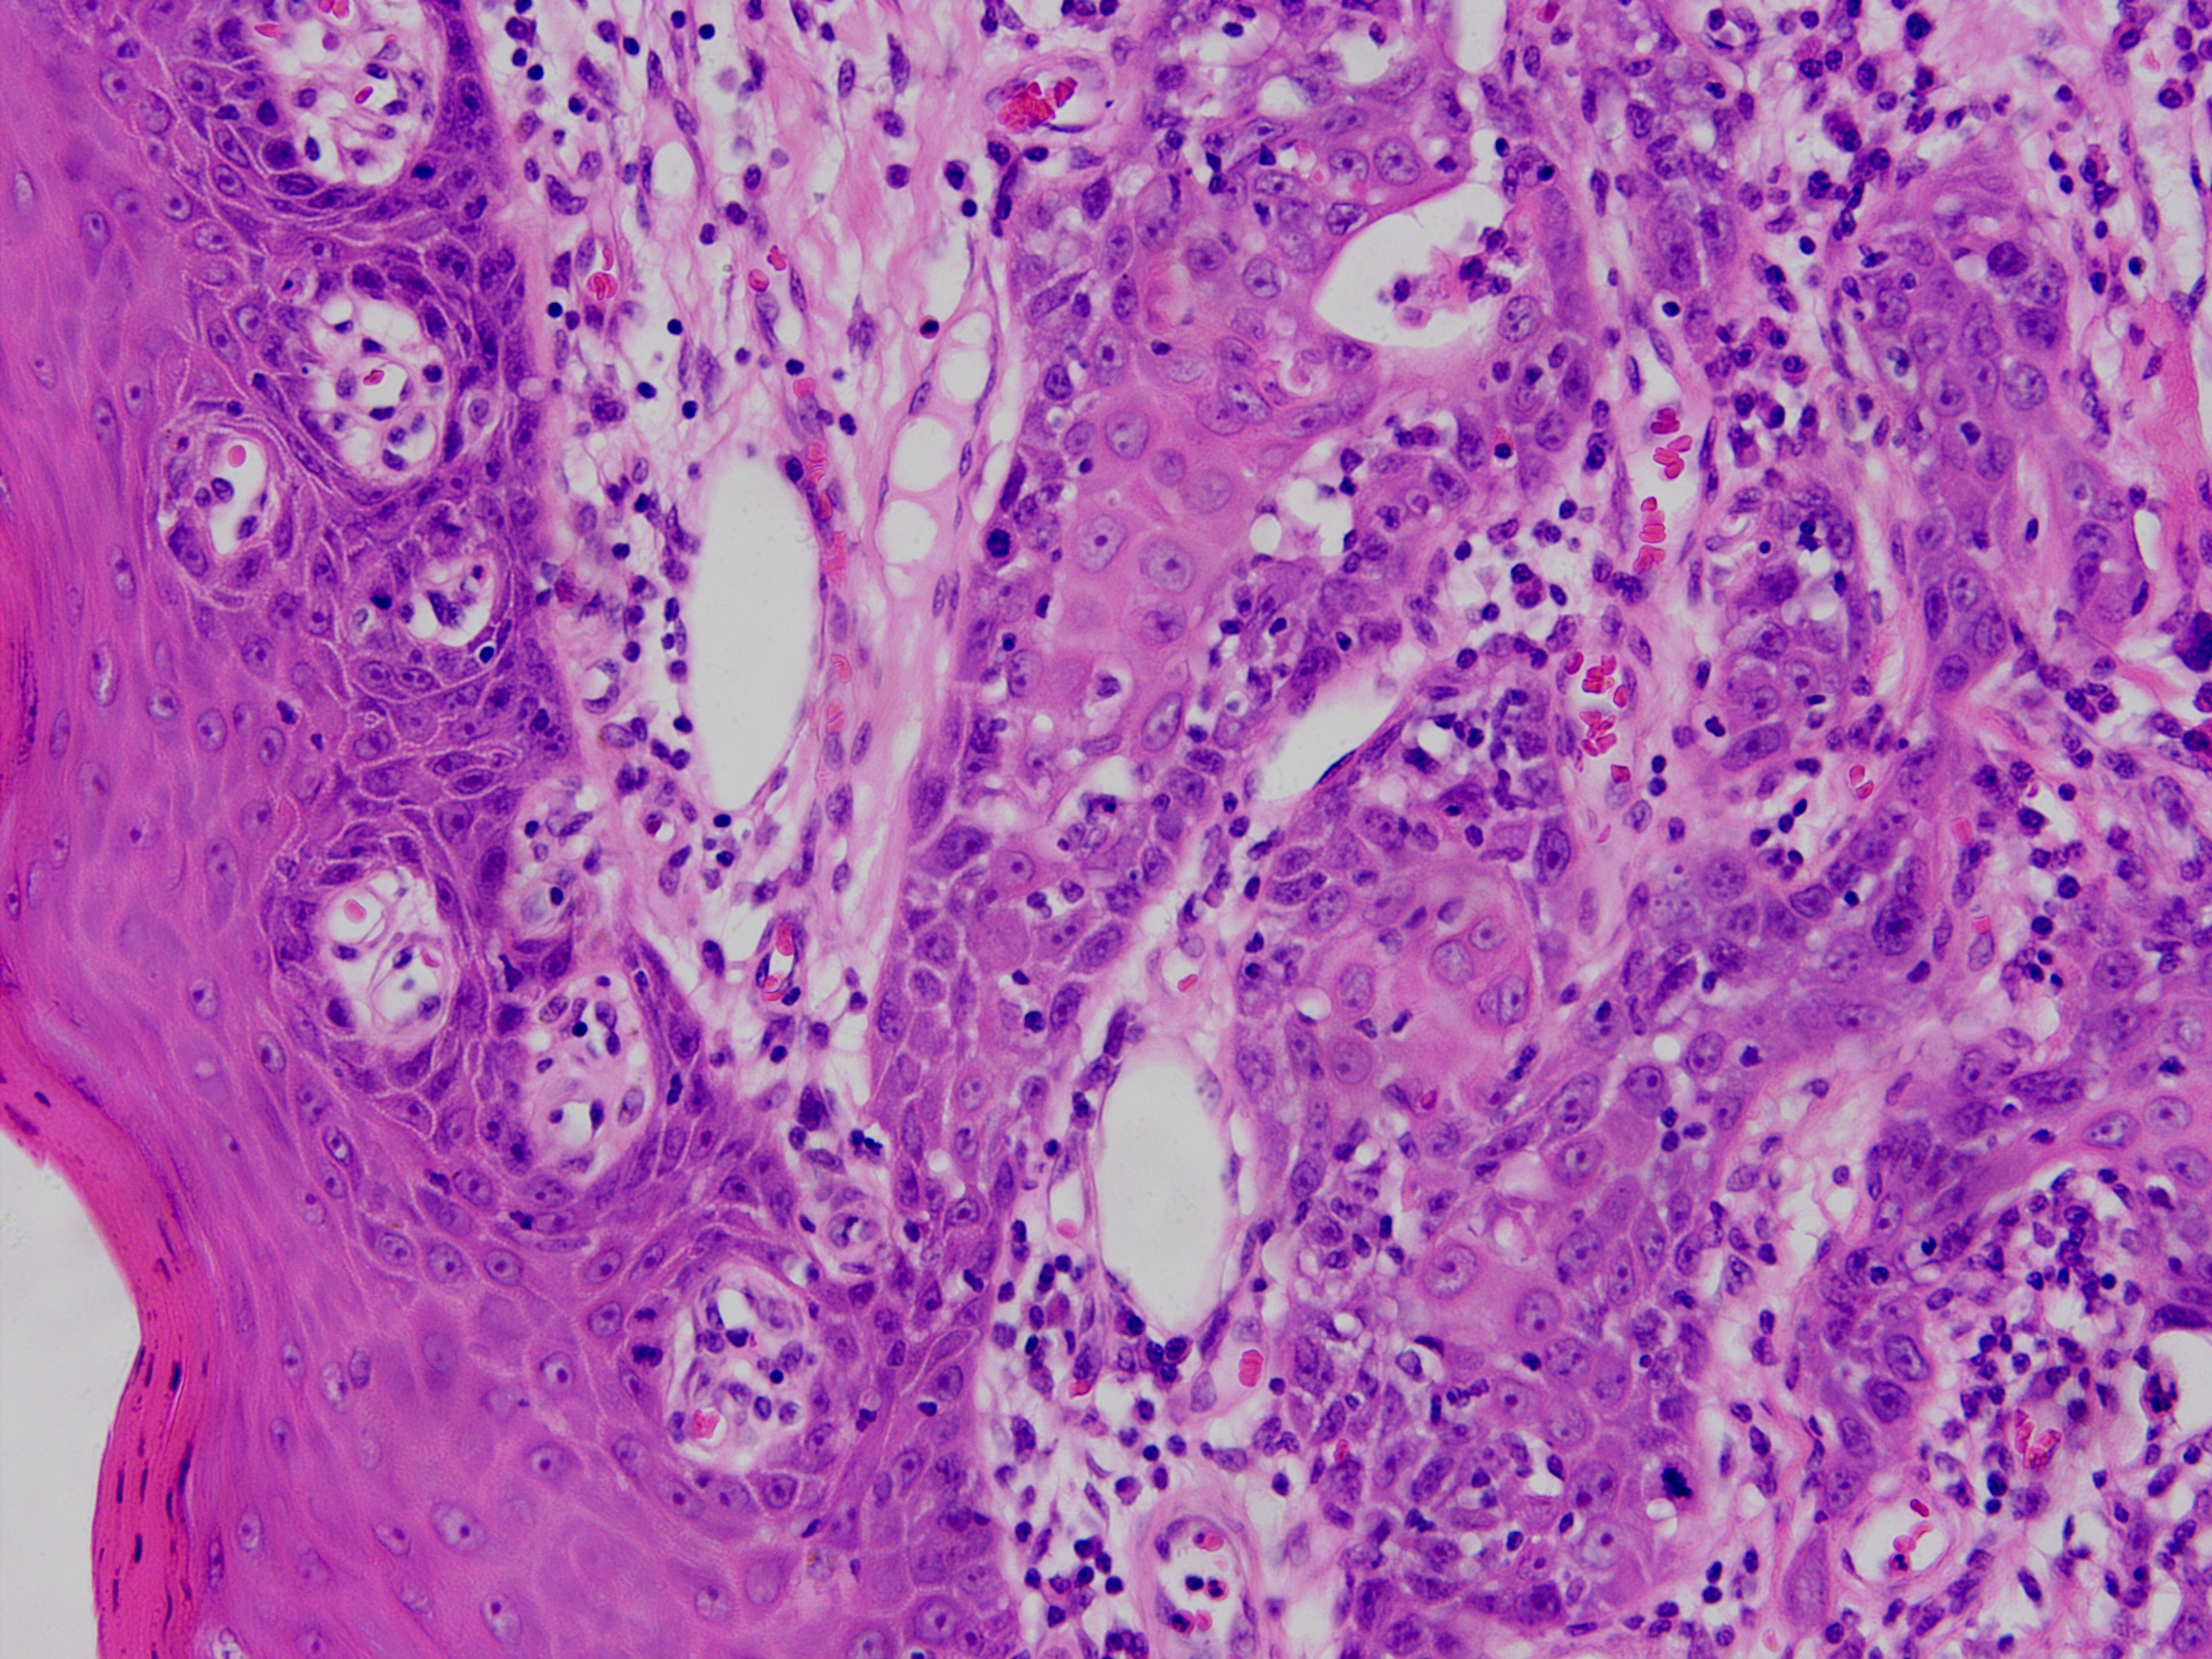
View 1: 20× objective.
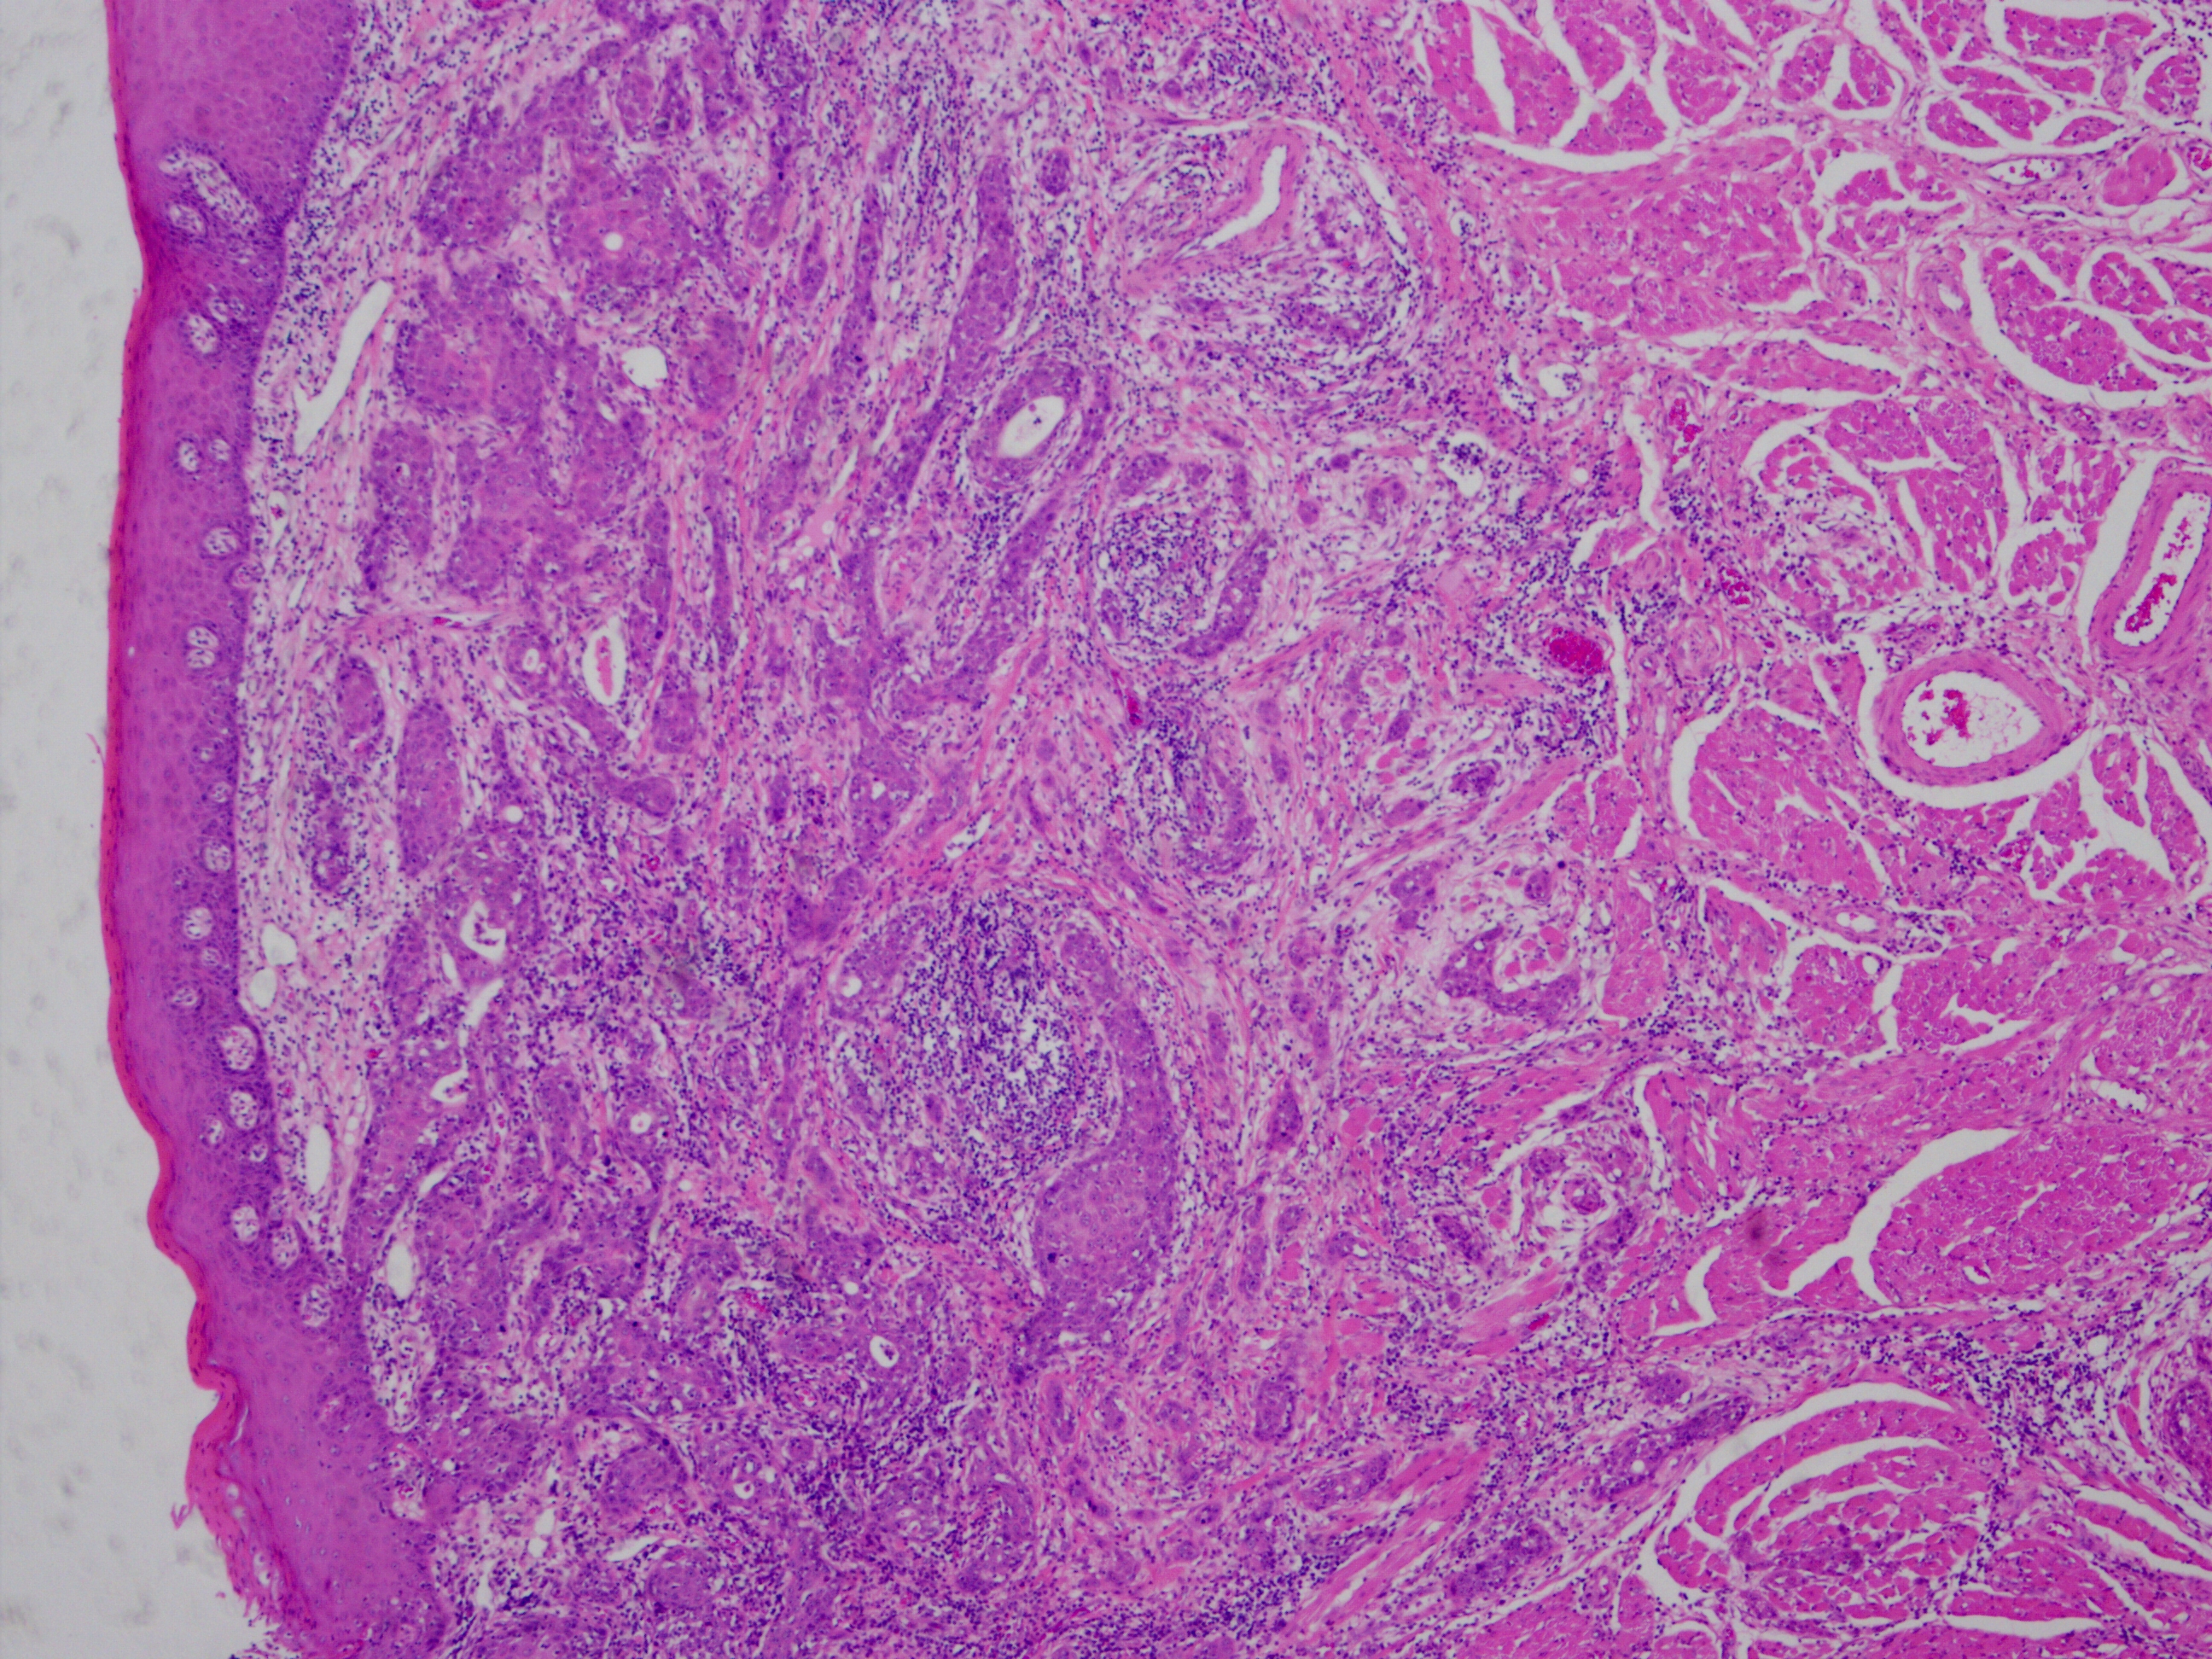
View 2: 4× objective.
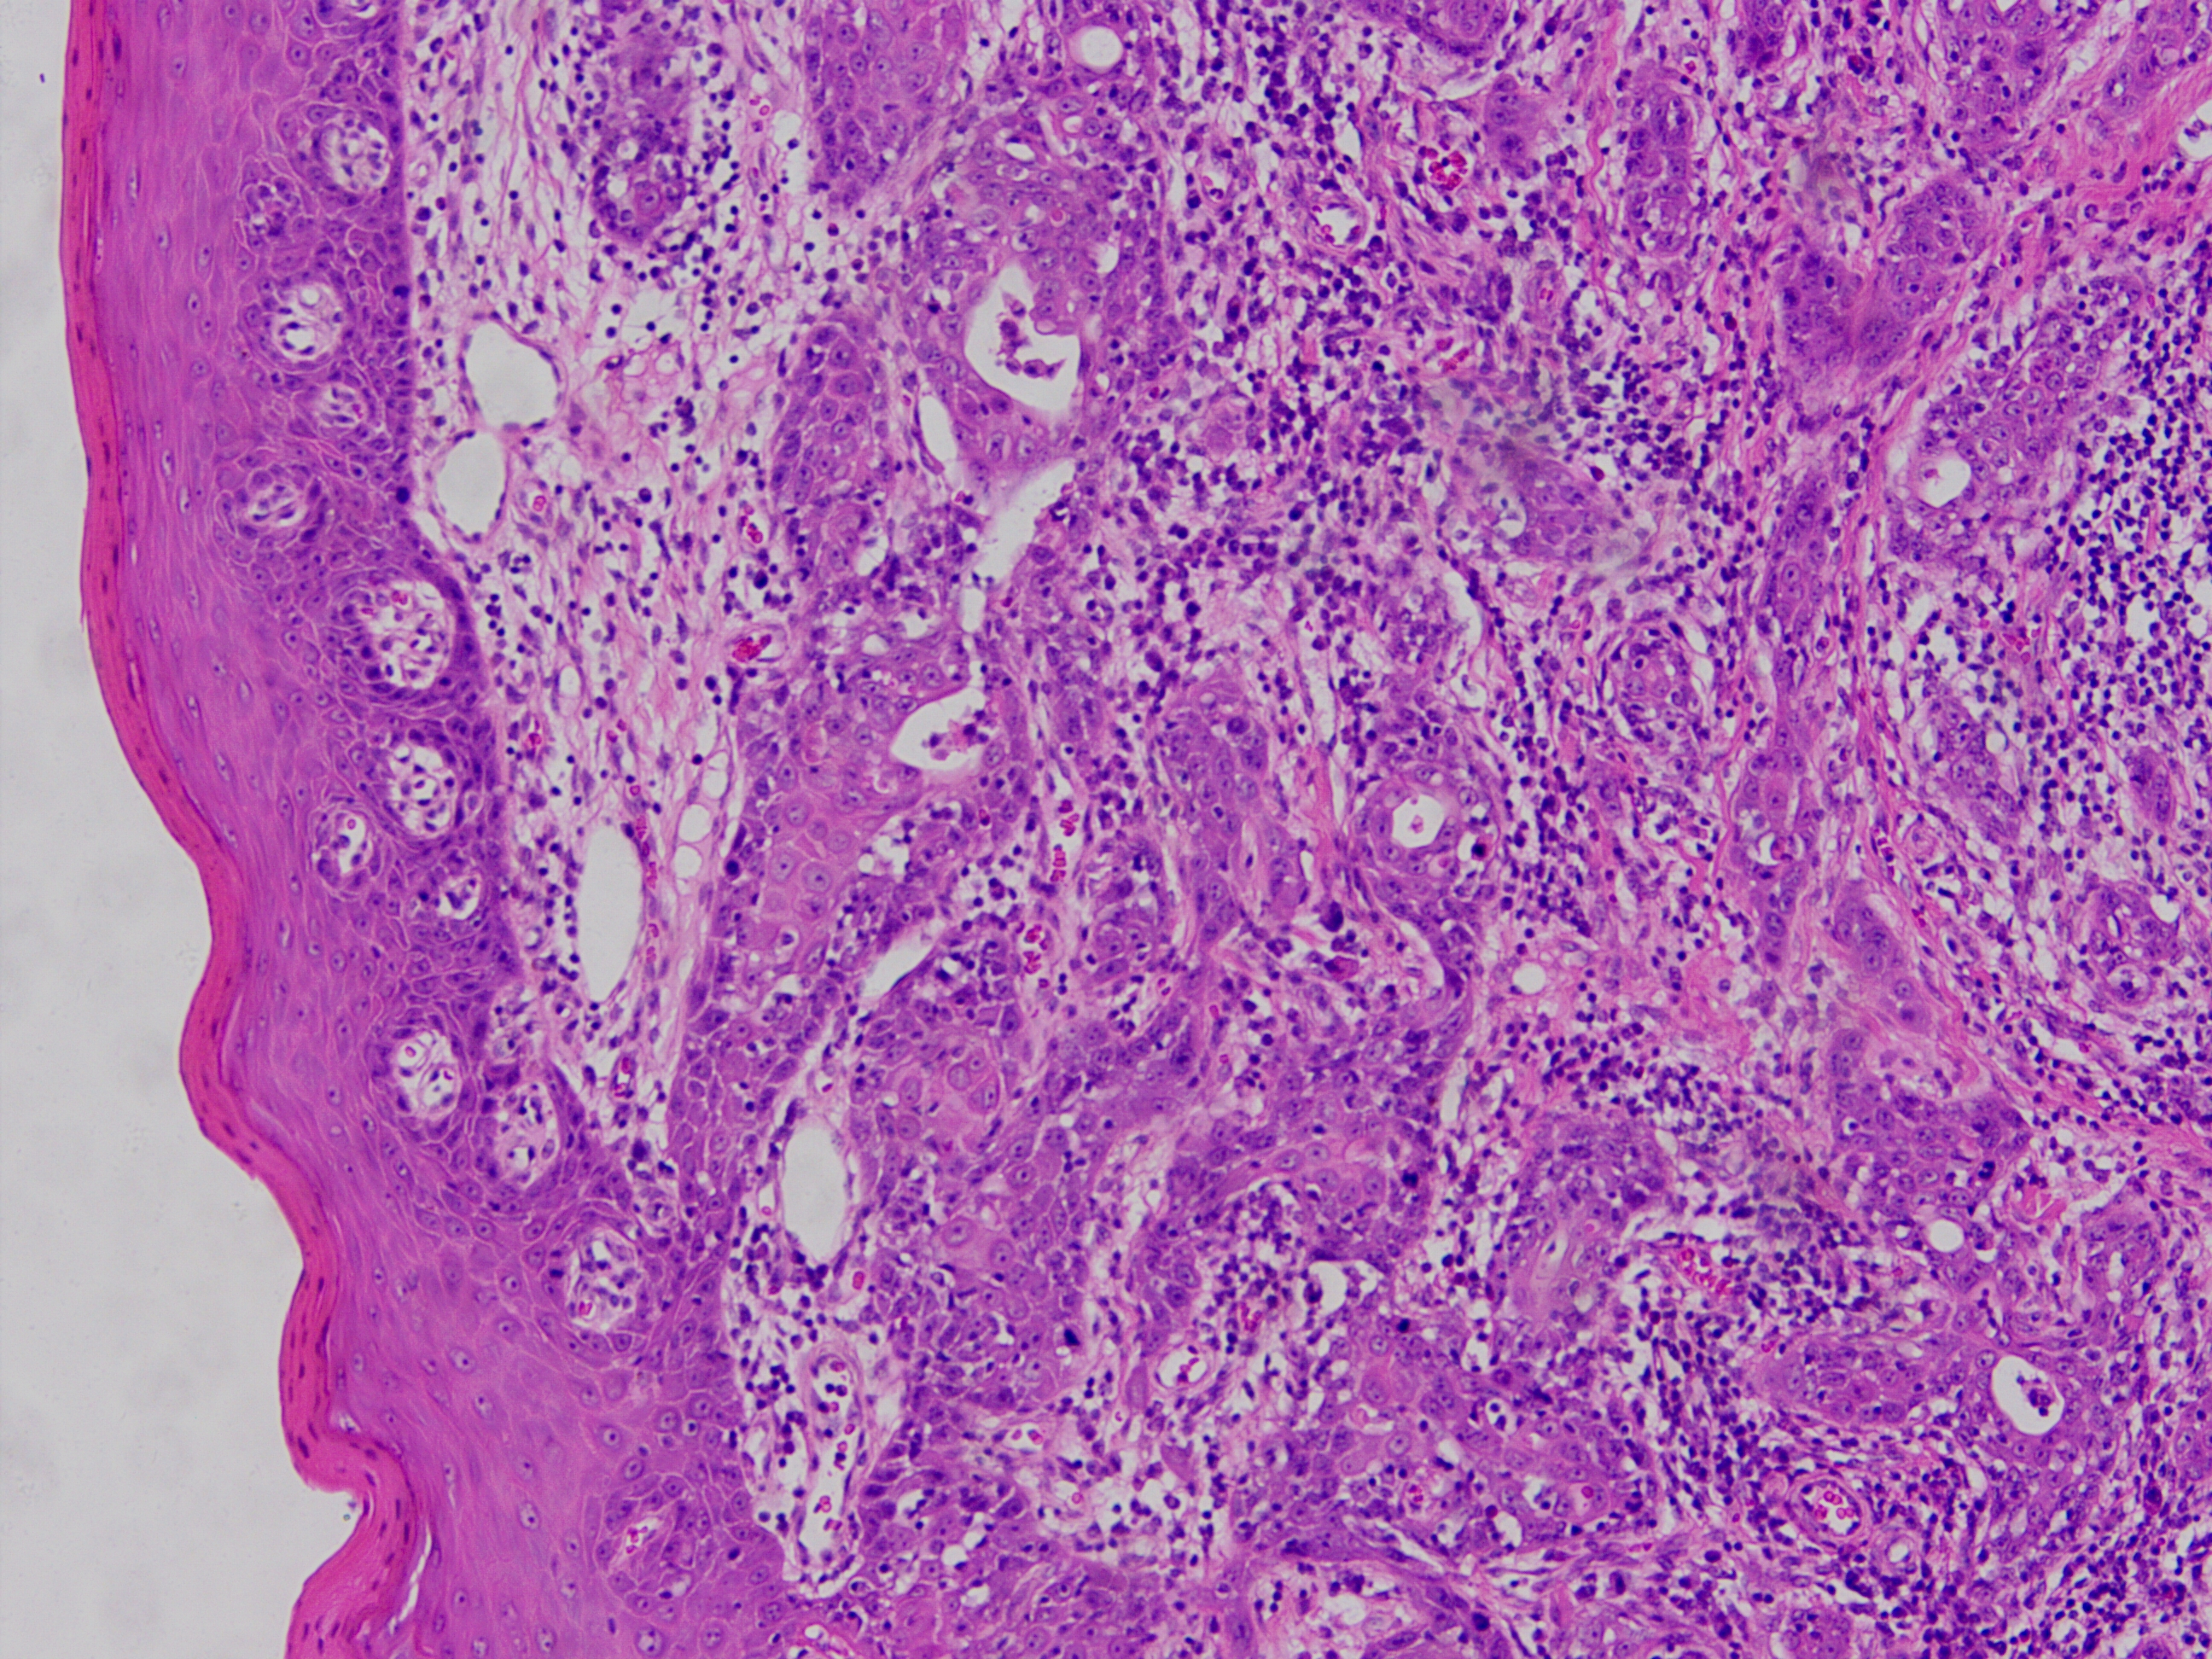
View 3: 10× objective.
H&E section from the tongue showing the tumor.
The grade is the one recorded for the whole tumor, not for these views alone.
The tumor was diagnosed as squamous cell carcinoma, well differentiated.